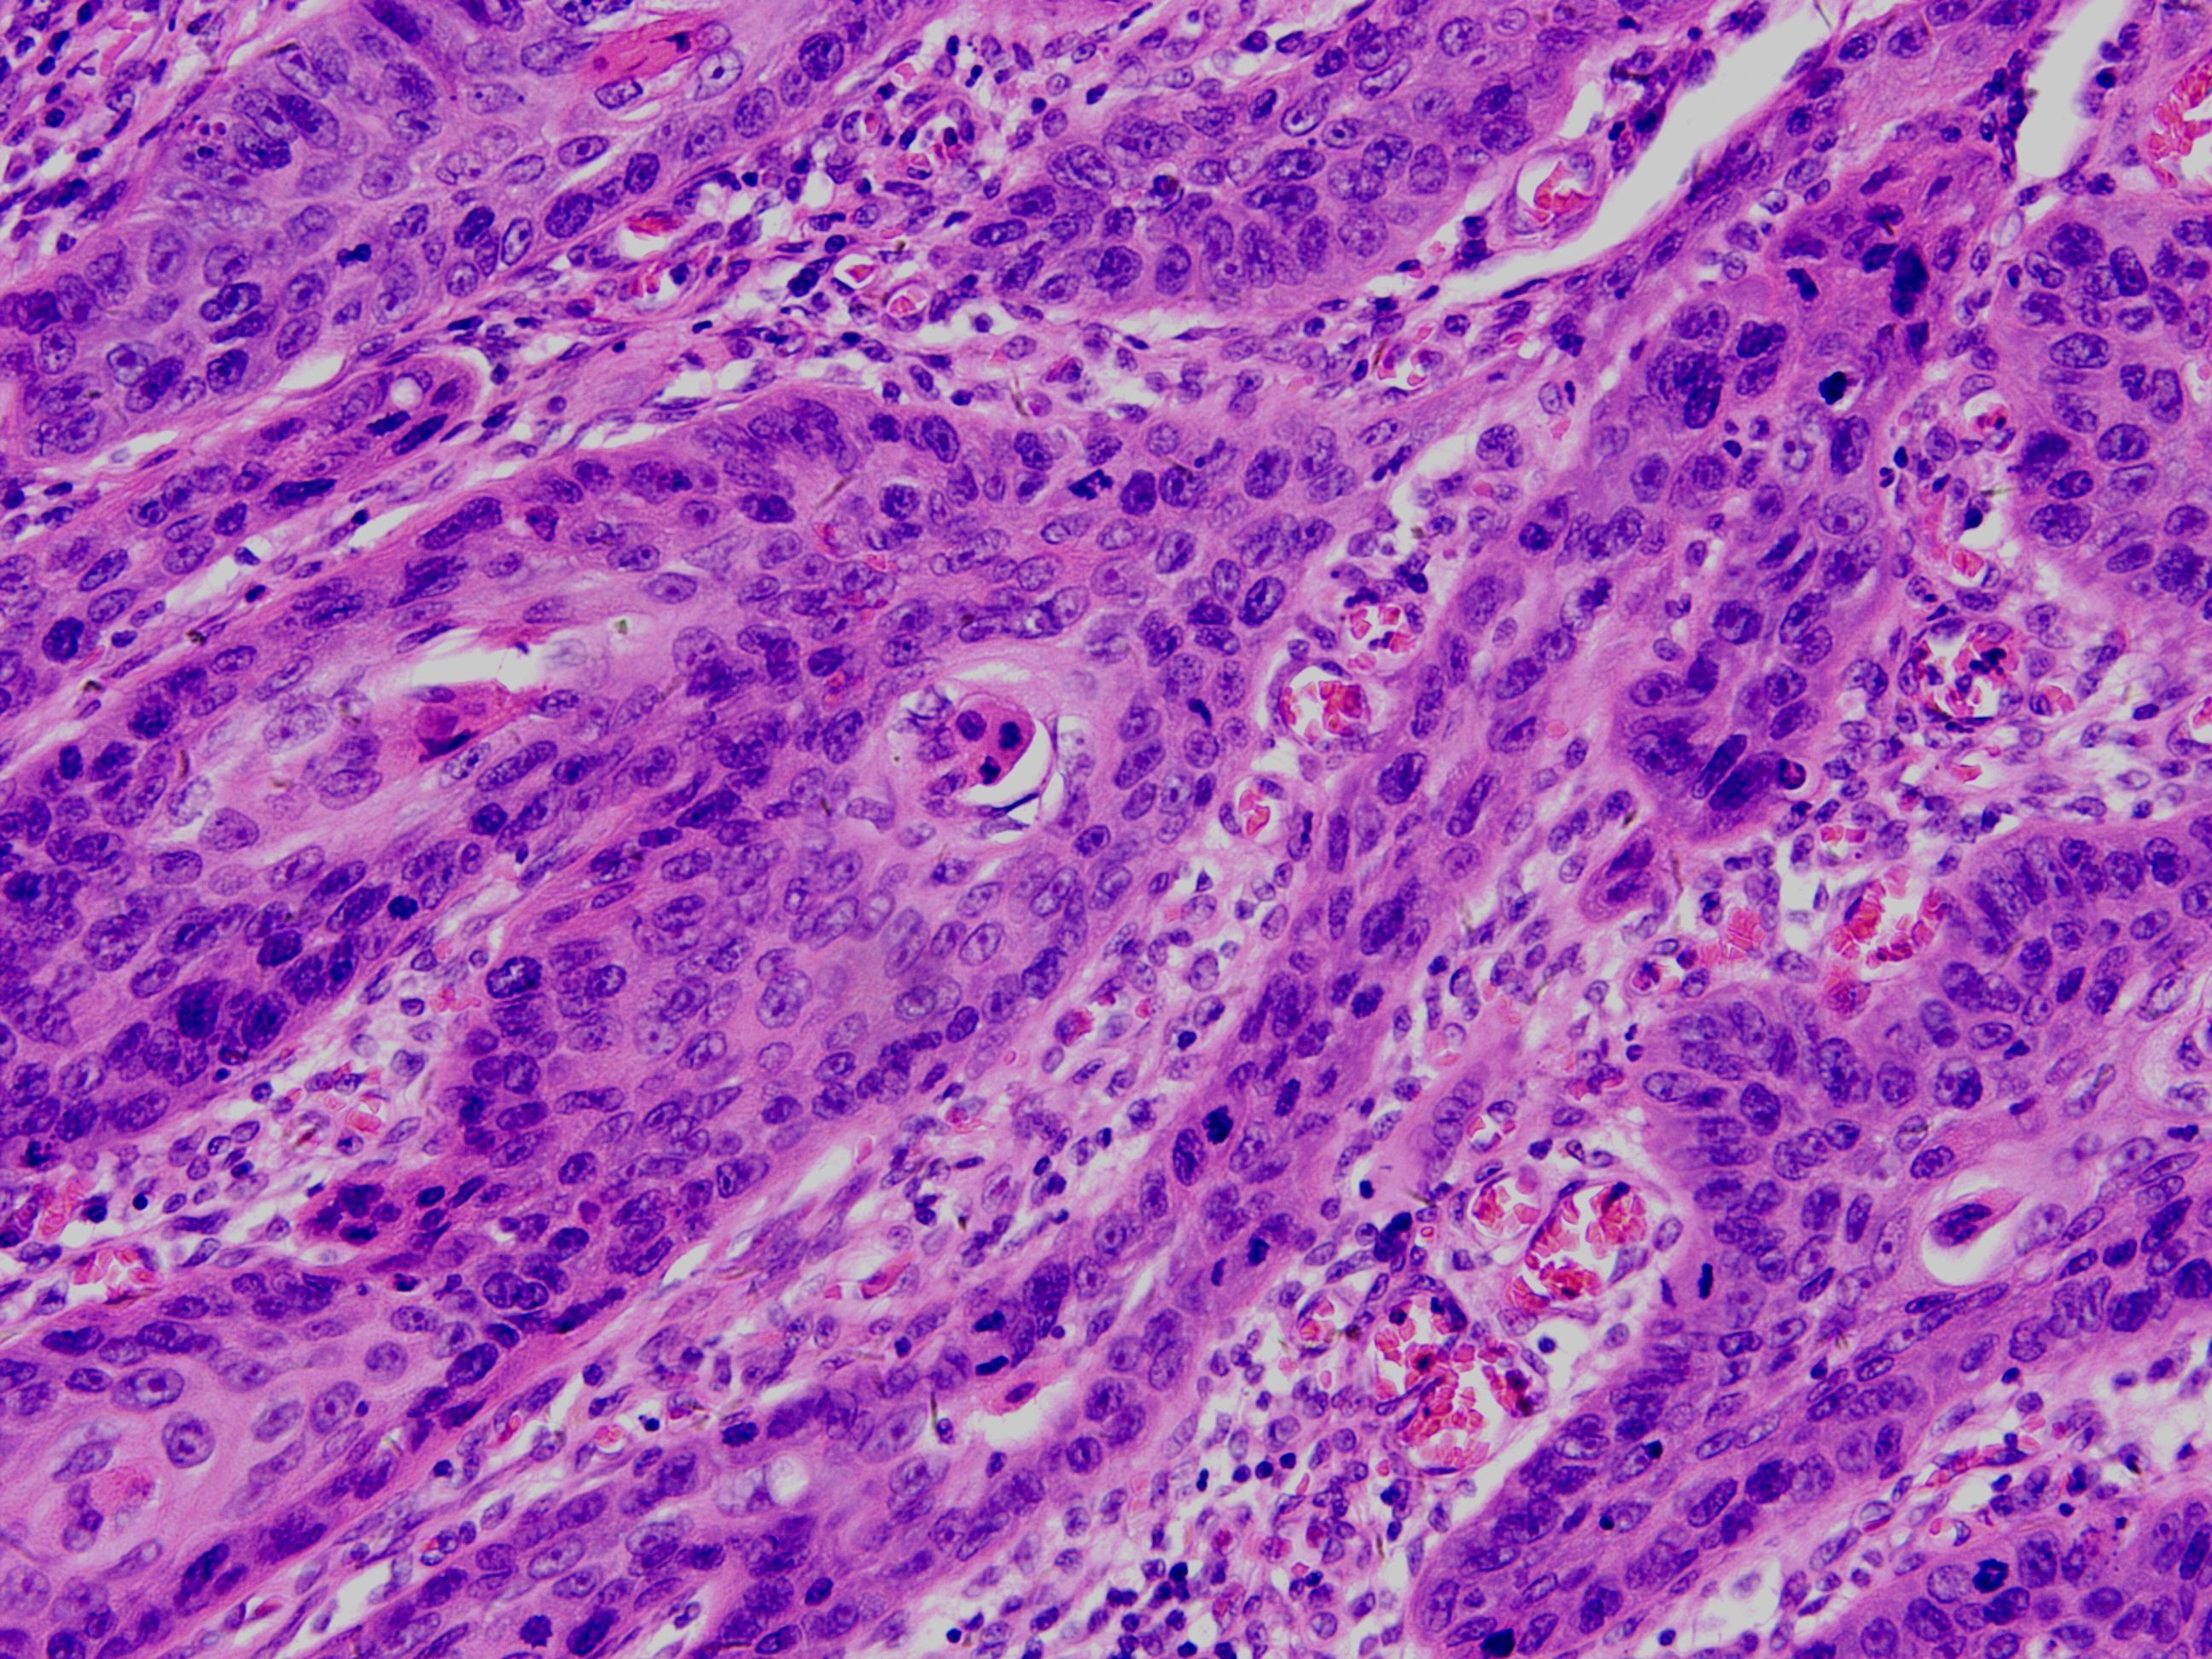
View 1: 20× objective.
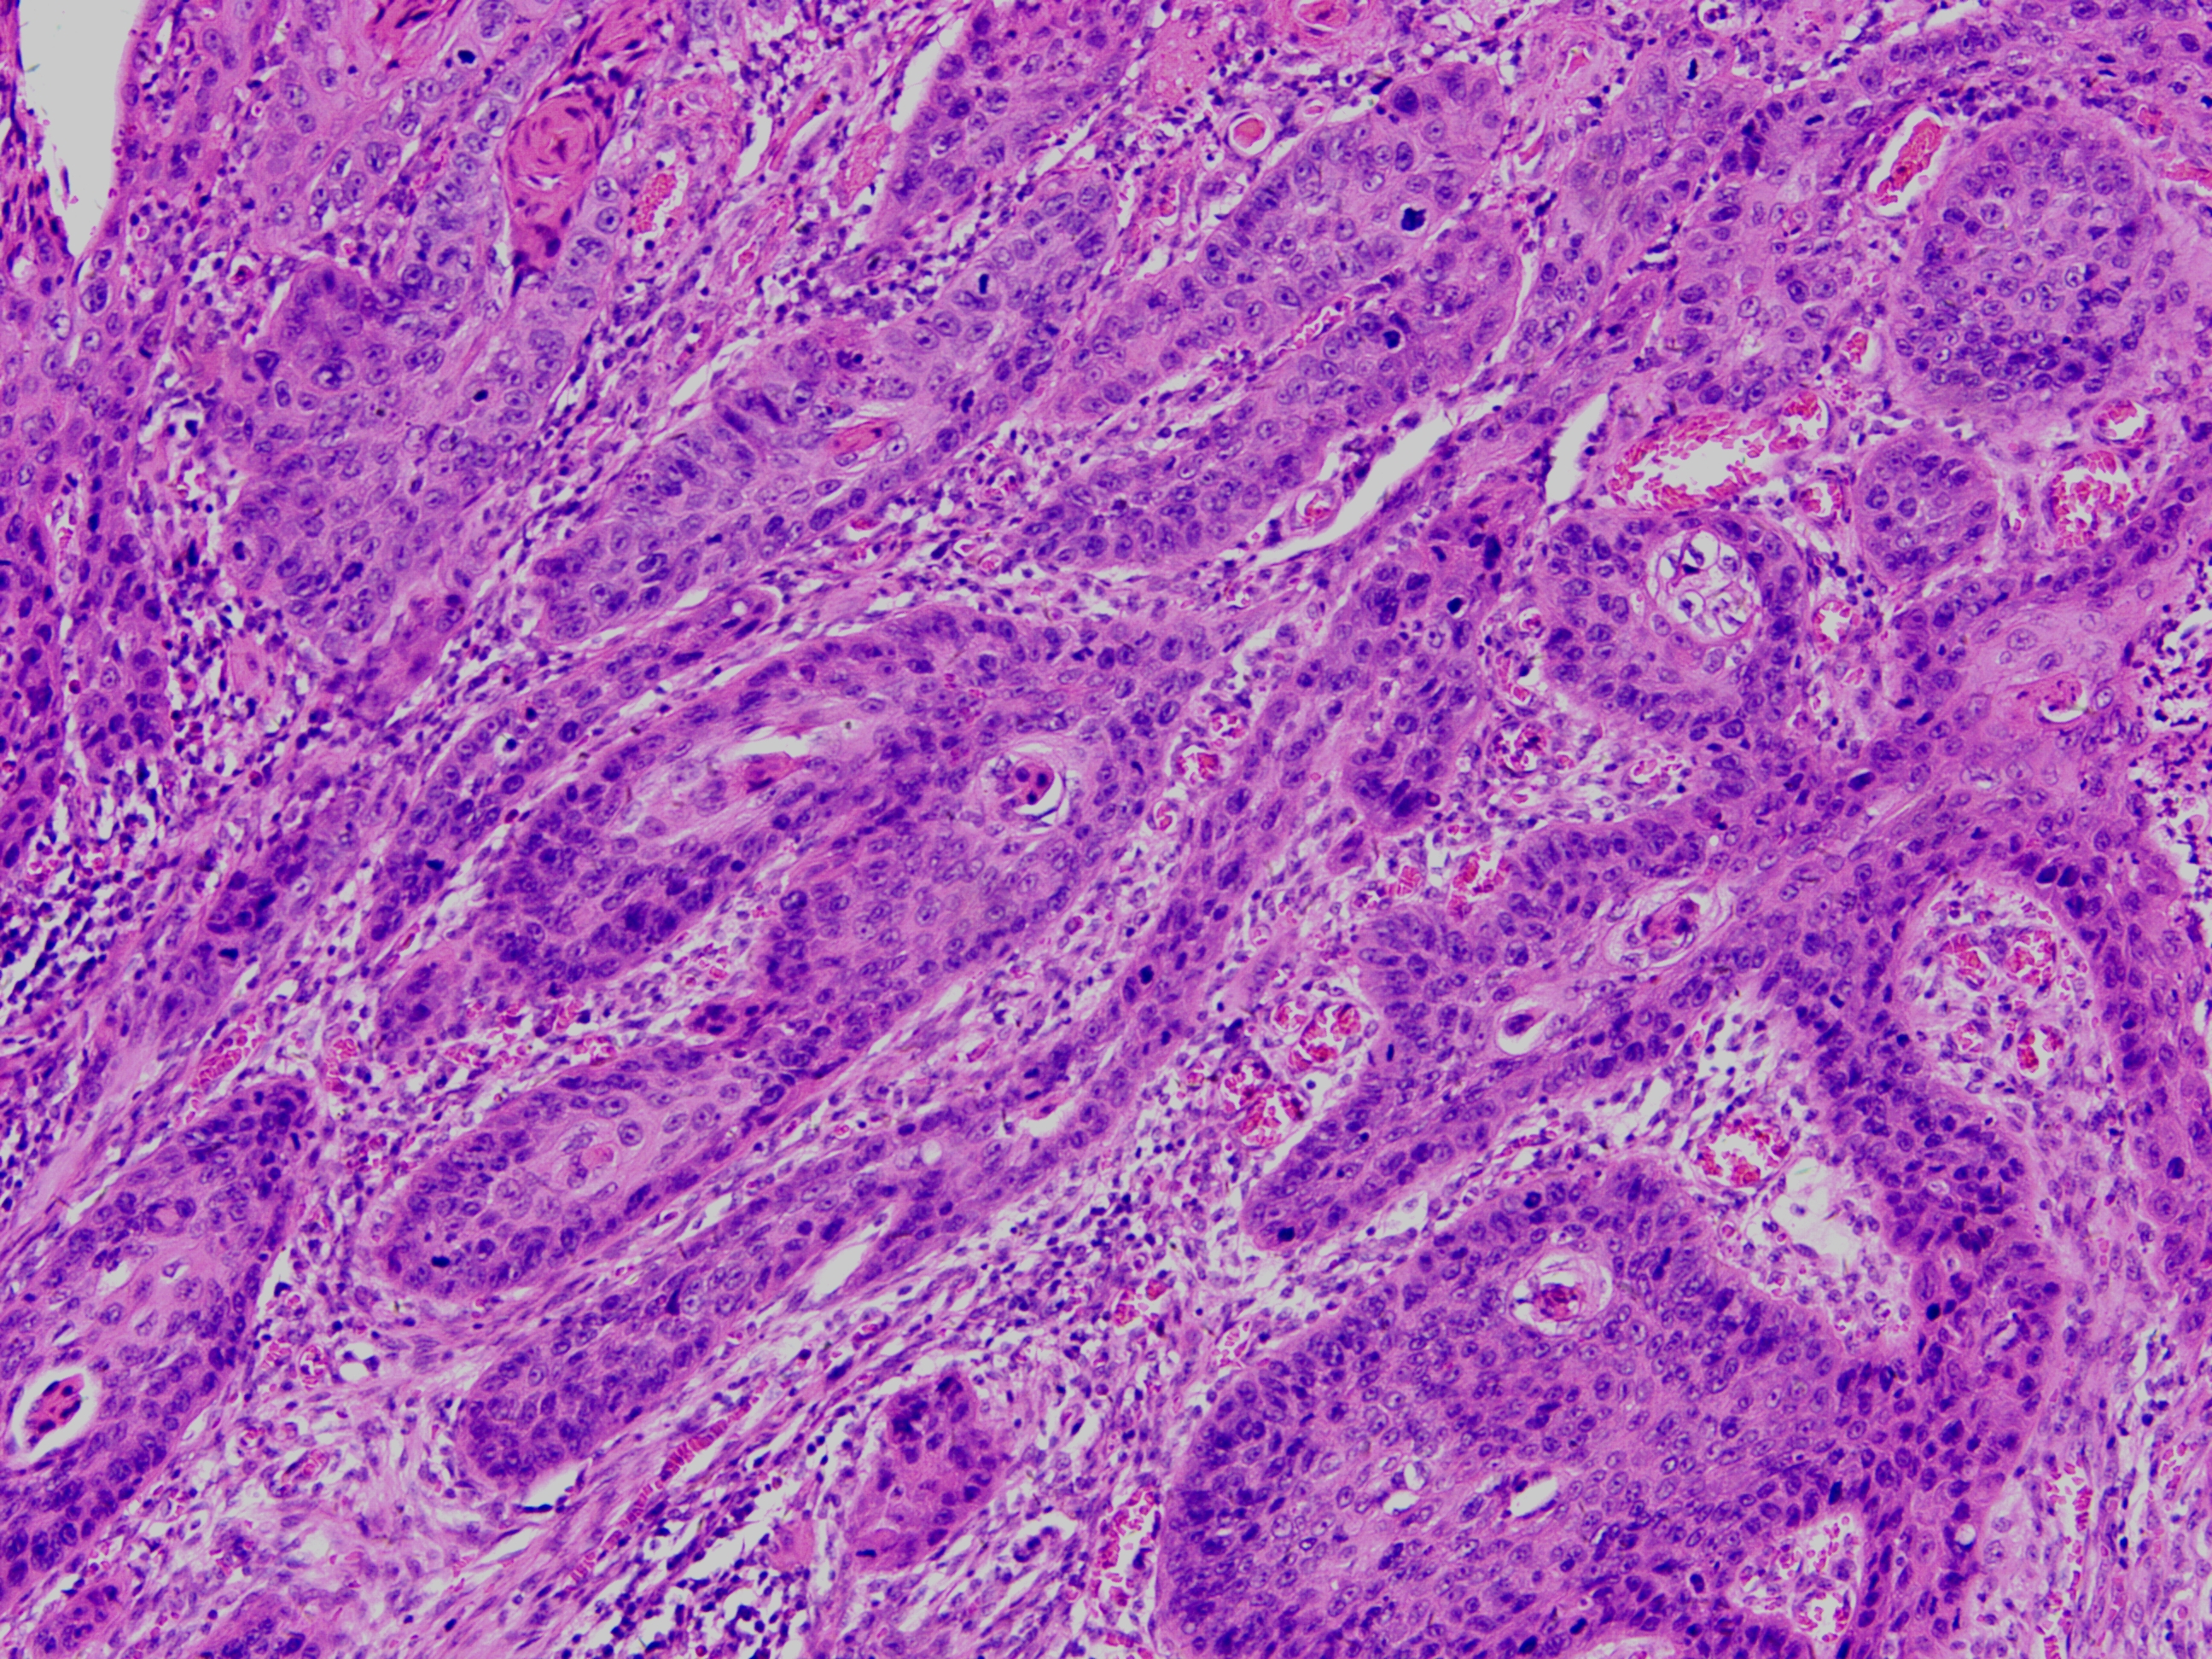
View 2: 10× objective.
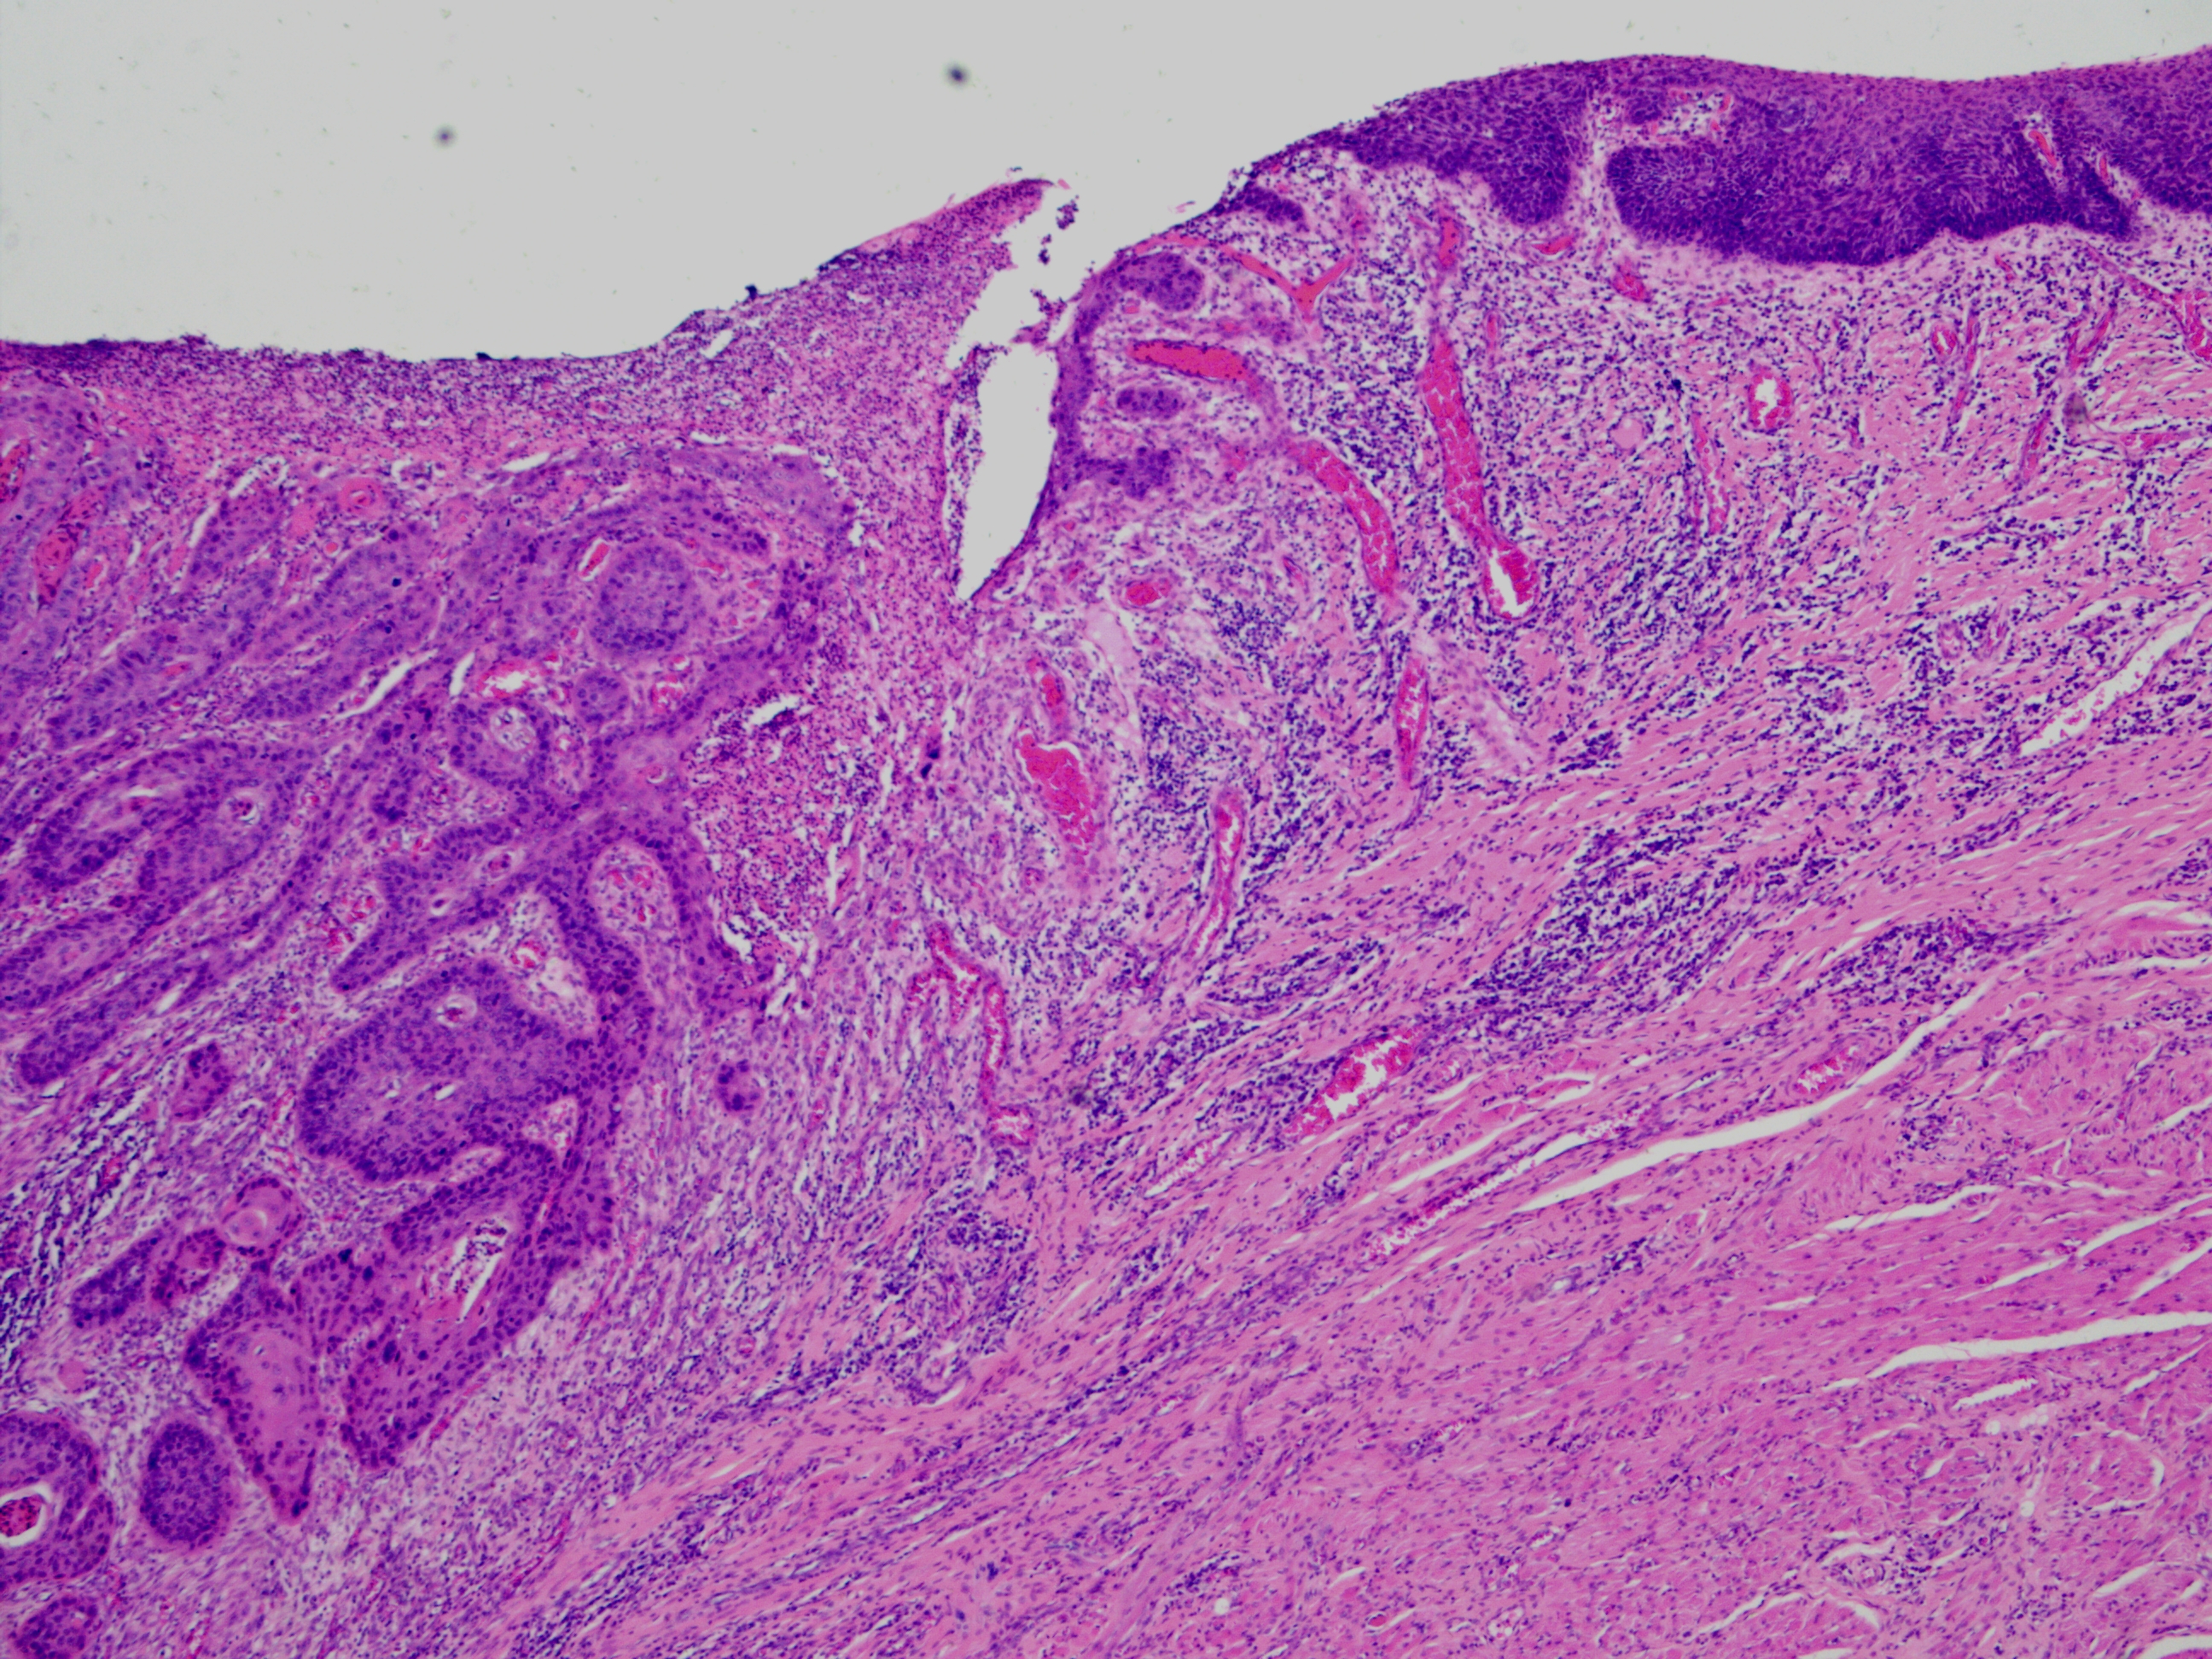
View 3: 4× objective.
Light microscopy, hematoxylin and eosin stain, tissue from the tongue. In view is the tumor.
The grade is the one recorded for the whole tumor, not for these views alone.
Diagnosis: oral squamous cell carcinoma
Histologic grade: moderately differentiated